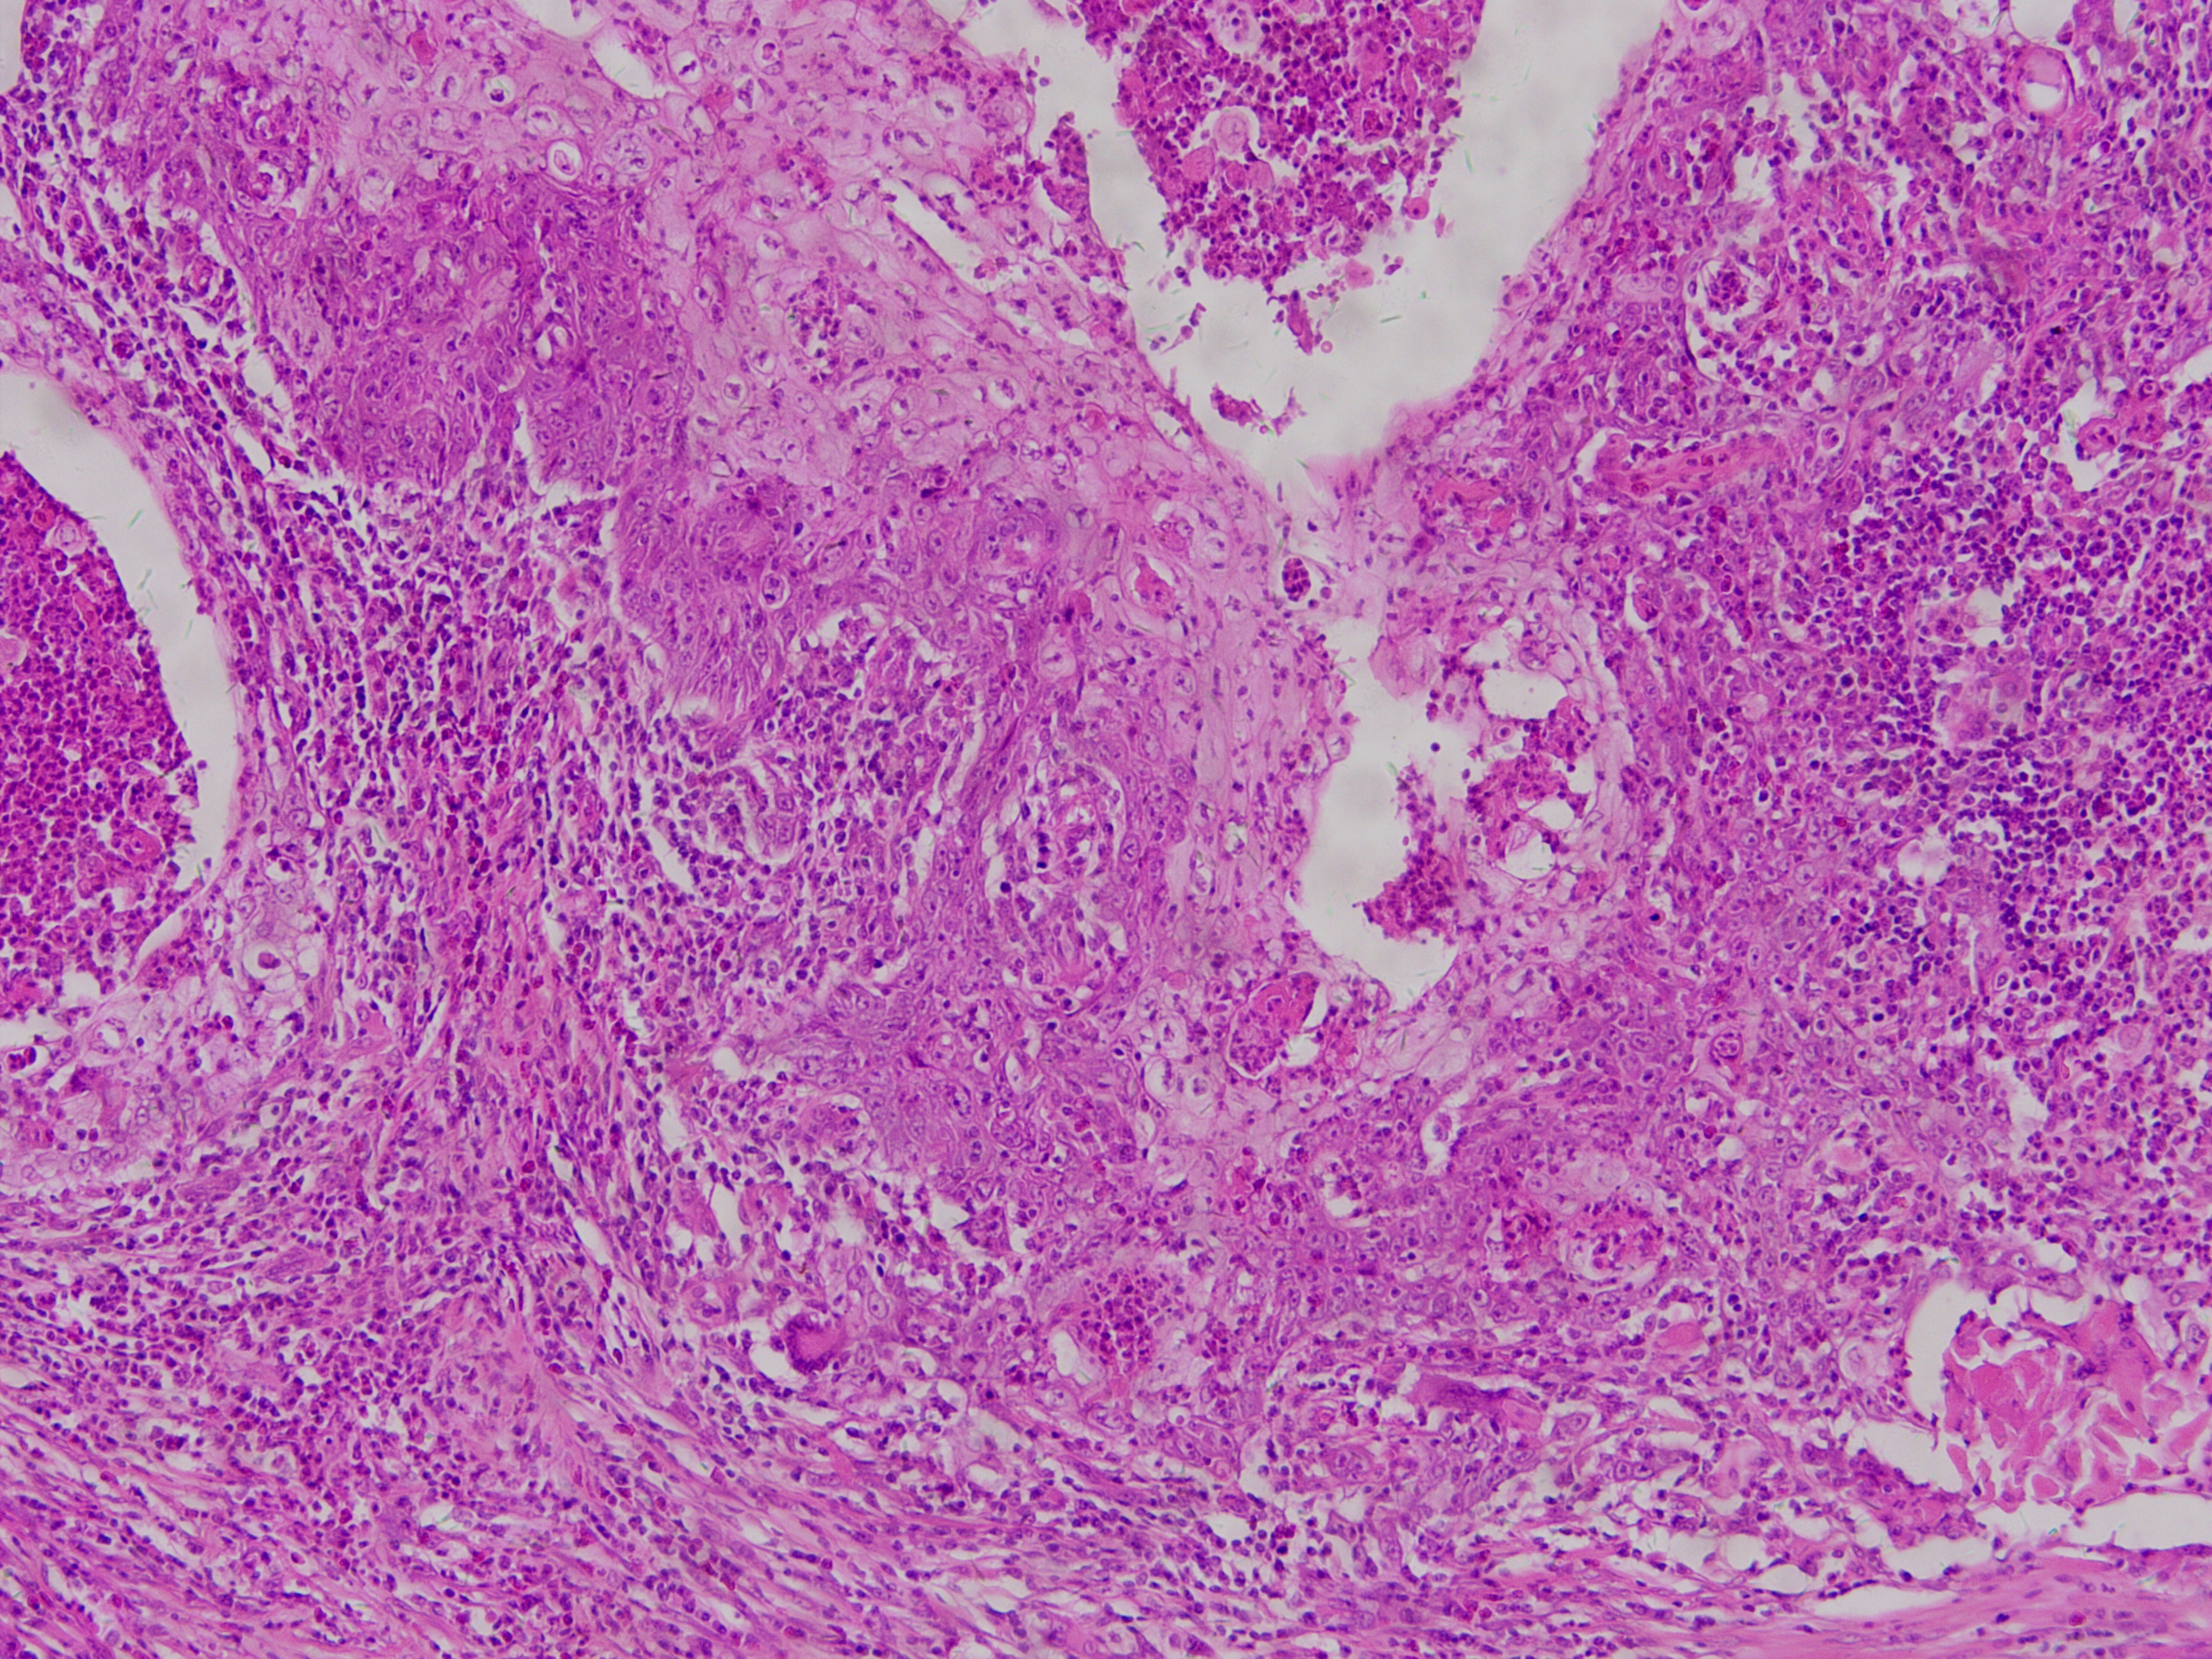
Figure 1. H&E, original magnification x100.
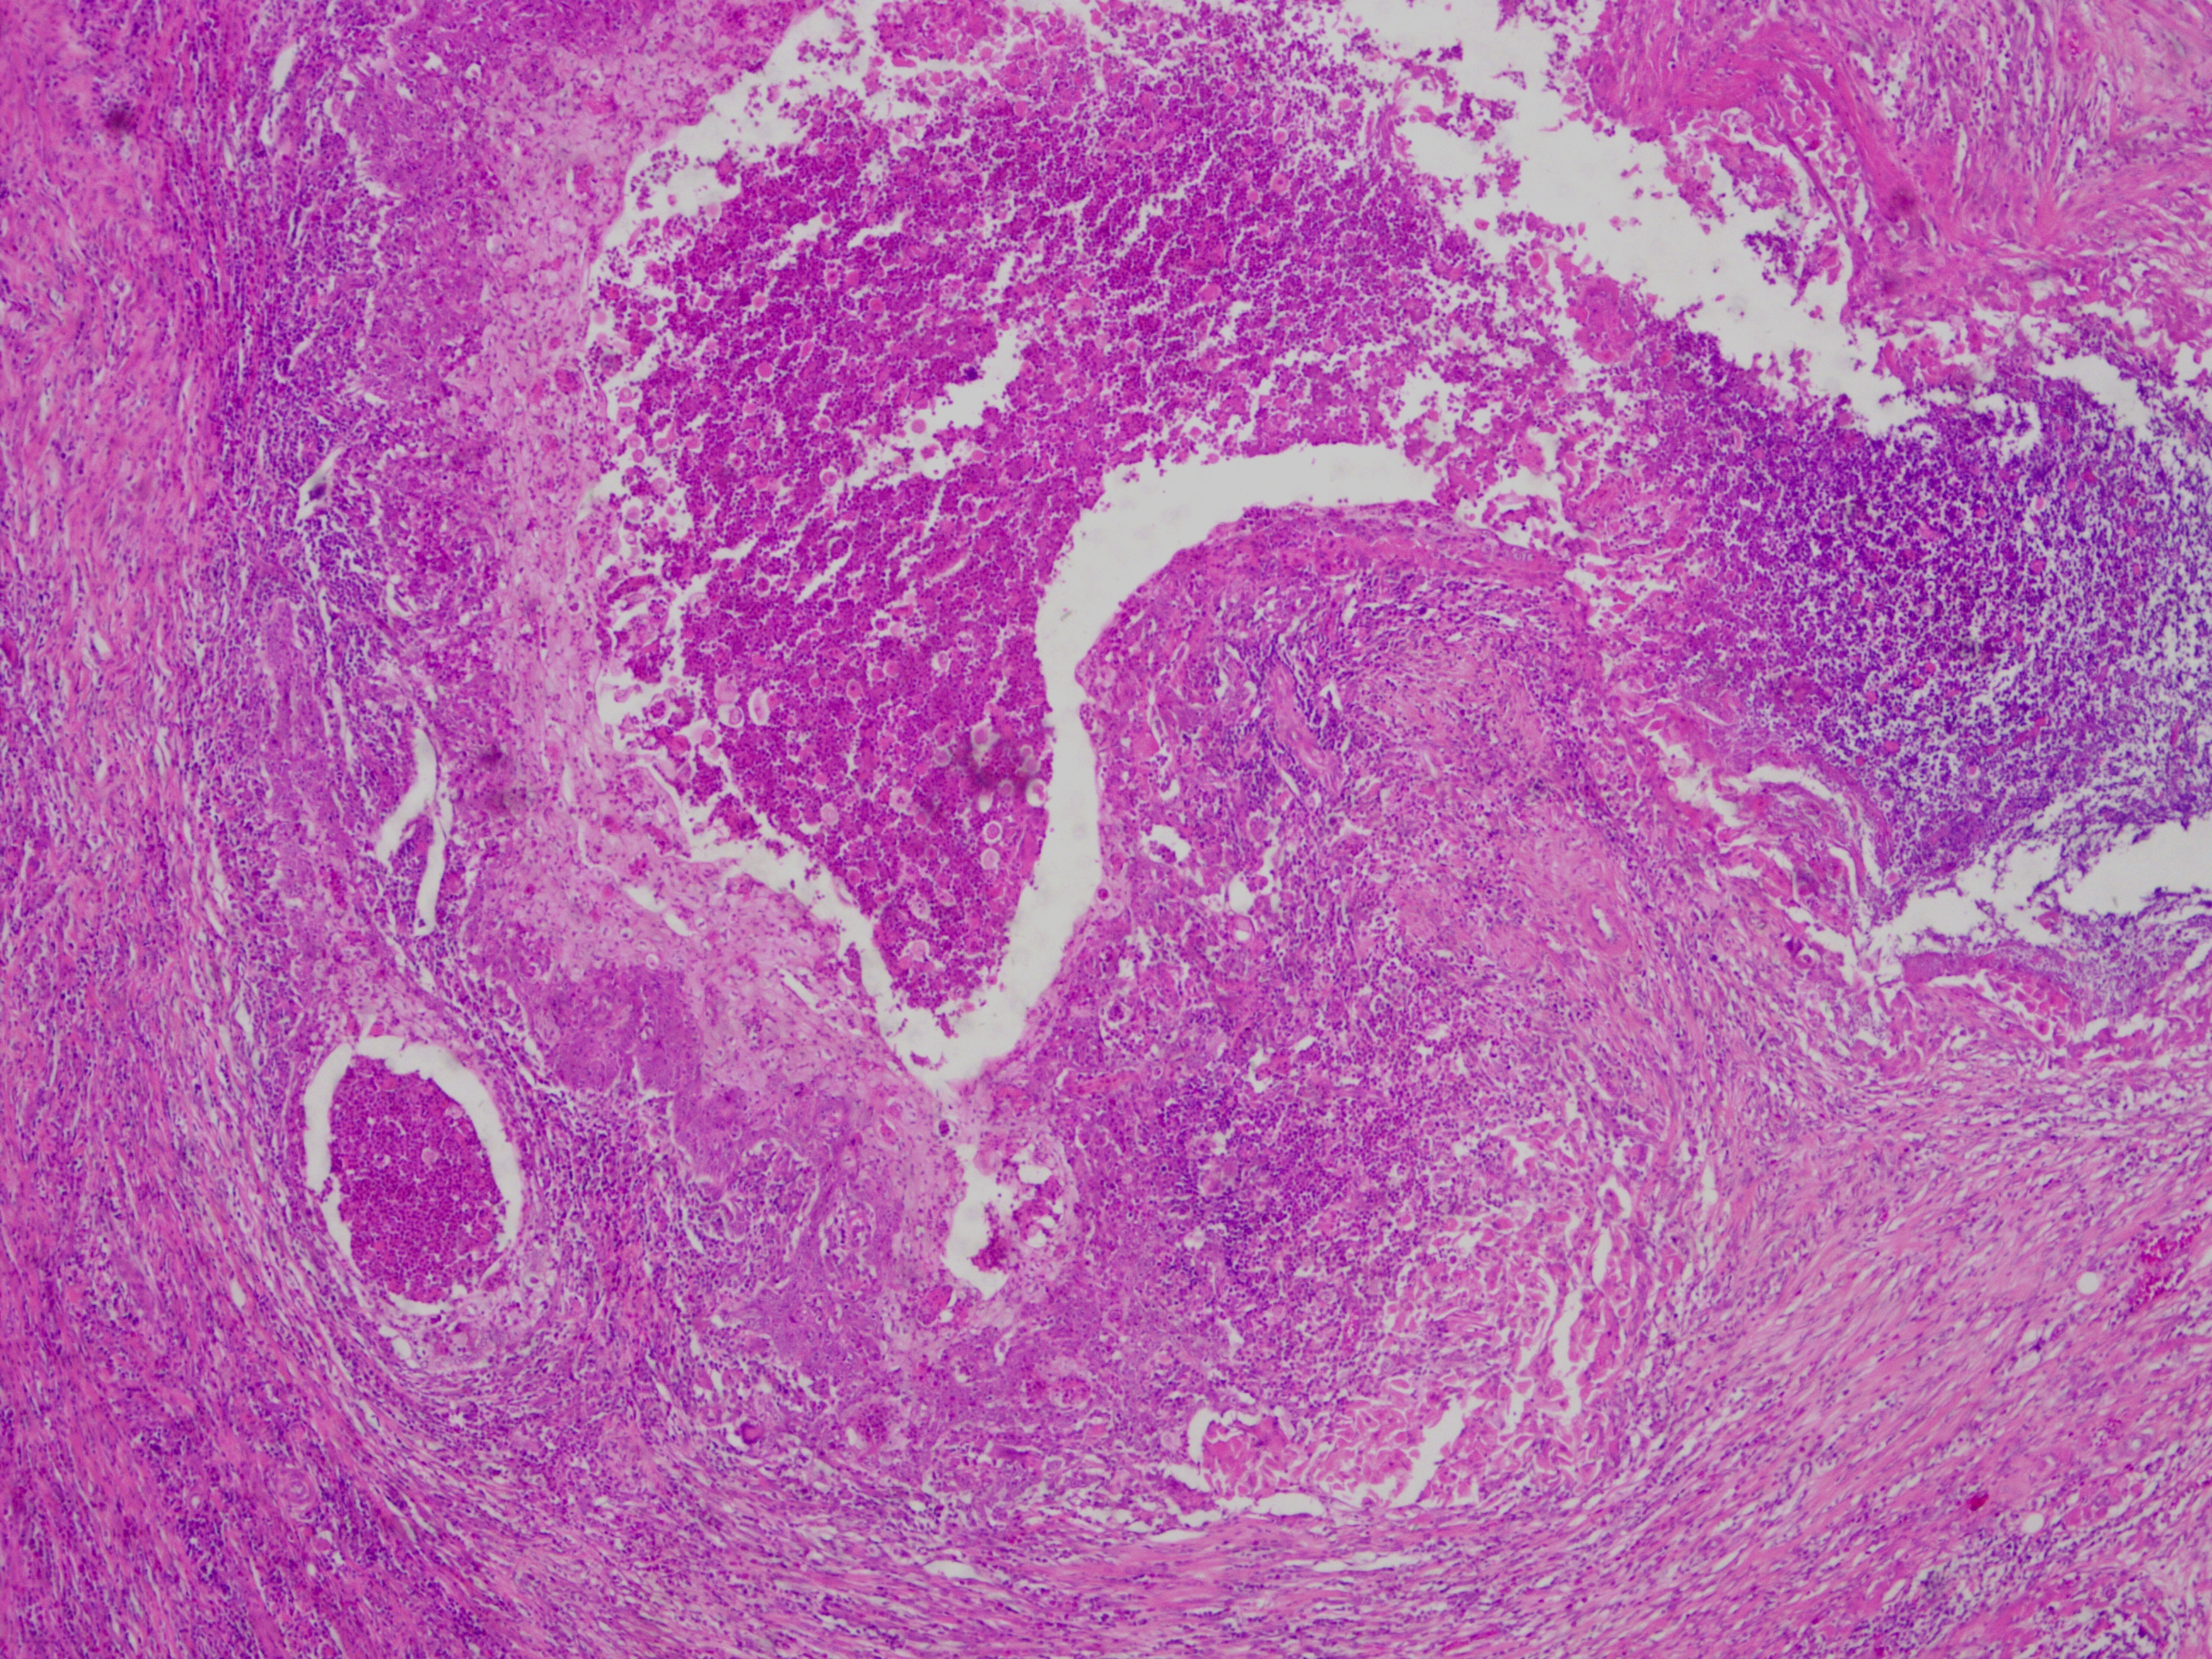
Figure 2. H&E, original magnification x40.
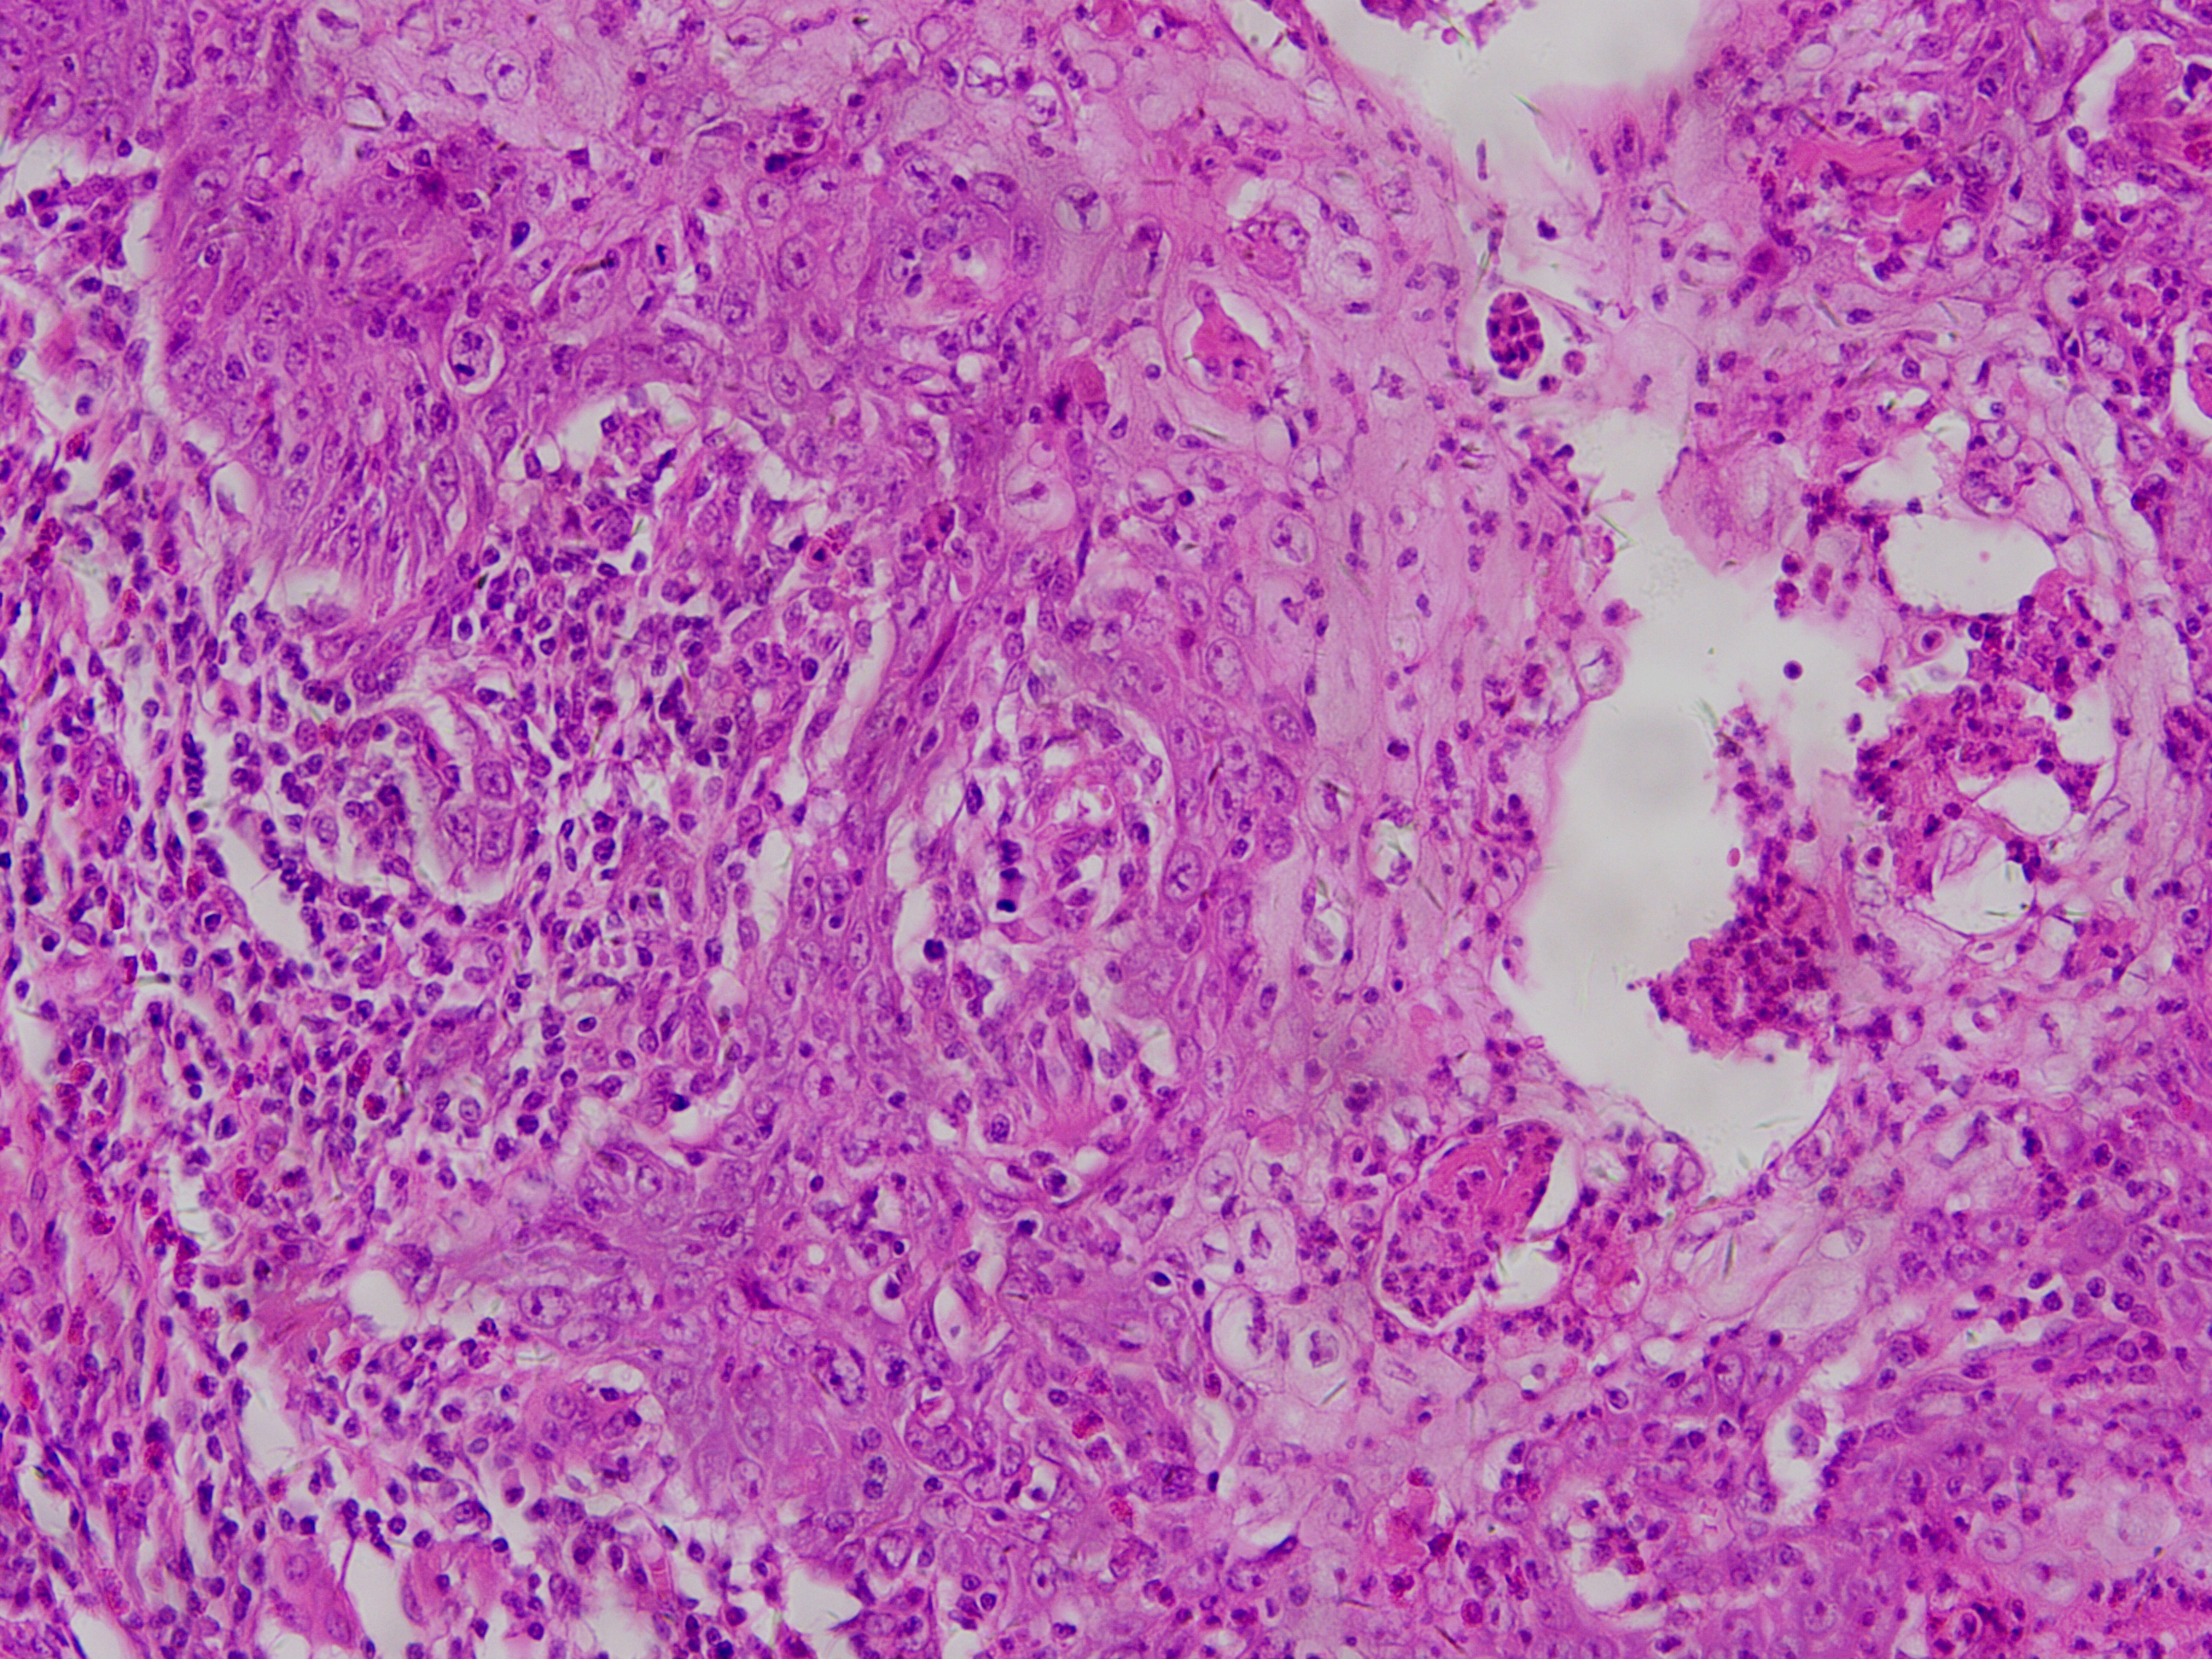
Figure 3. H&E, original magnification x200.
H&E-stained tissue from a patient who had surgery for a lesion of the inner cheek. The photos show the center of the lesion.
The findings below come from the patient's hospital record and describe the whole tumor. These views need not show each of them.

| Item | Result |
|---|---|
| Diagnosis | oral squamous cell carcinoma |
| Tumor differentiation | poorly differentiated |
| Perineural invasion (PNI) | none recorded |
| Vascular invasion | none recorded |
| Regional lymph node metastasis | none recorded |
| Surgical margin | clear of tumor |